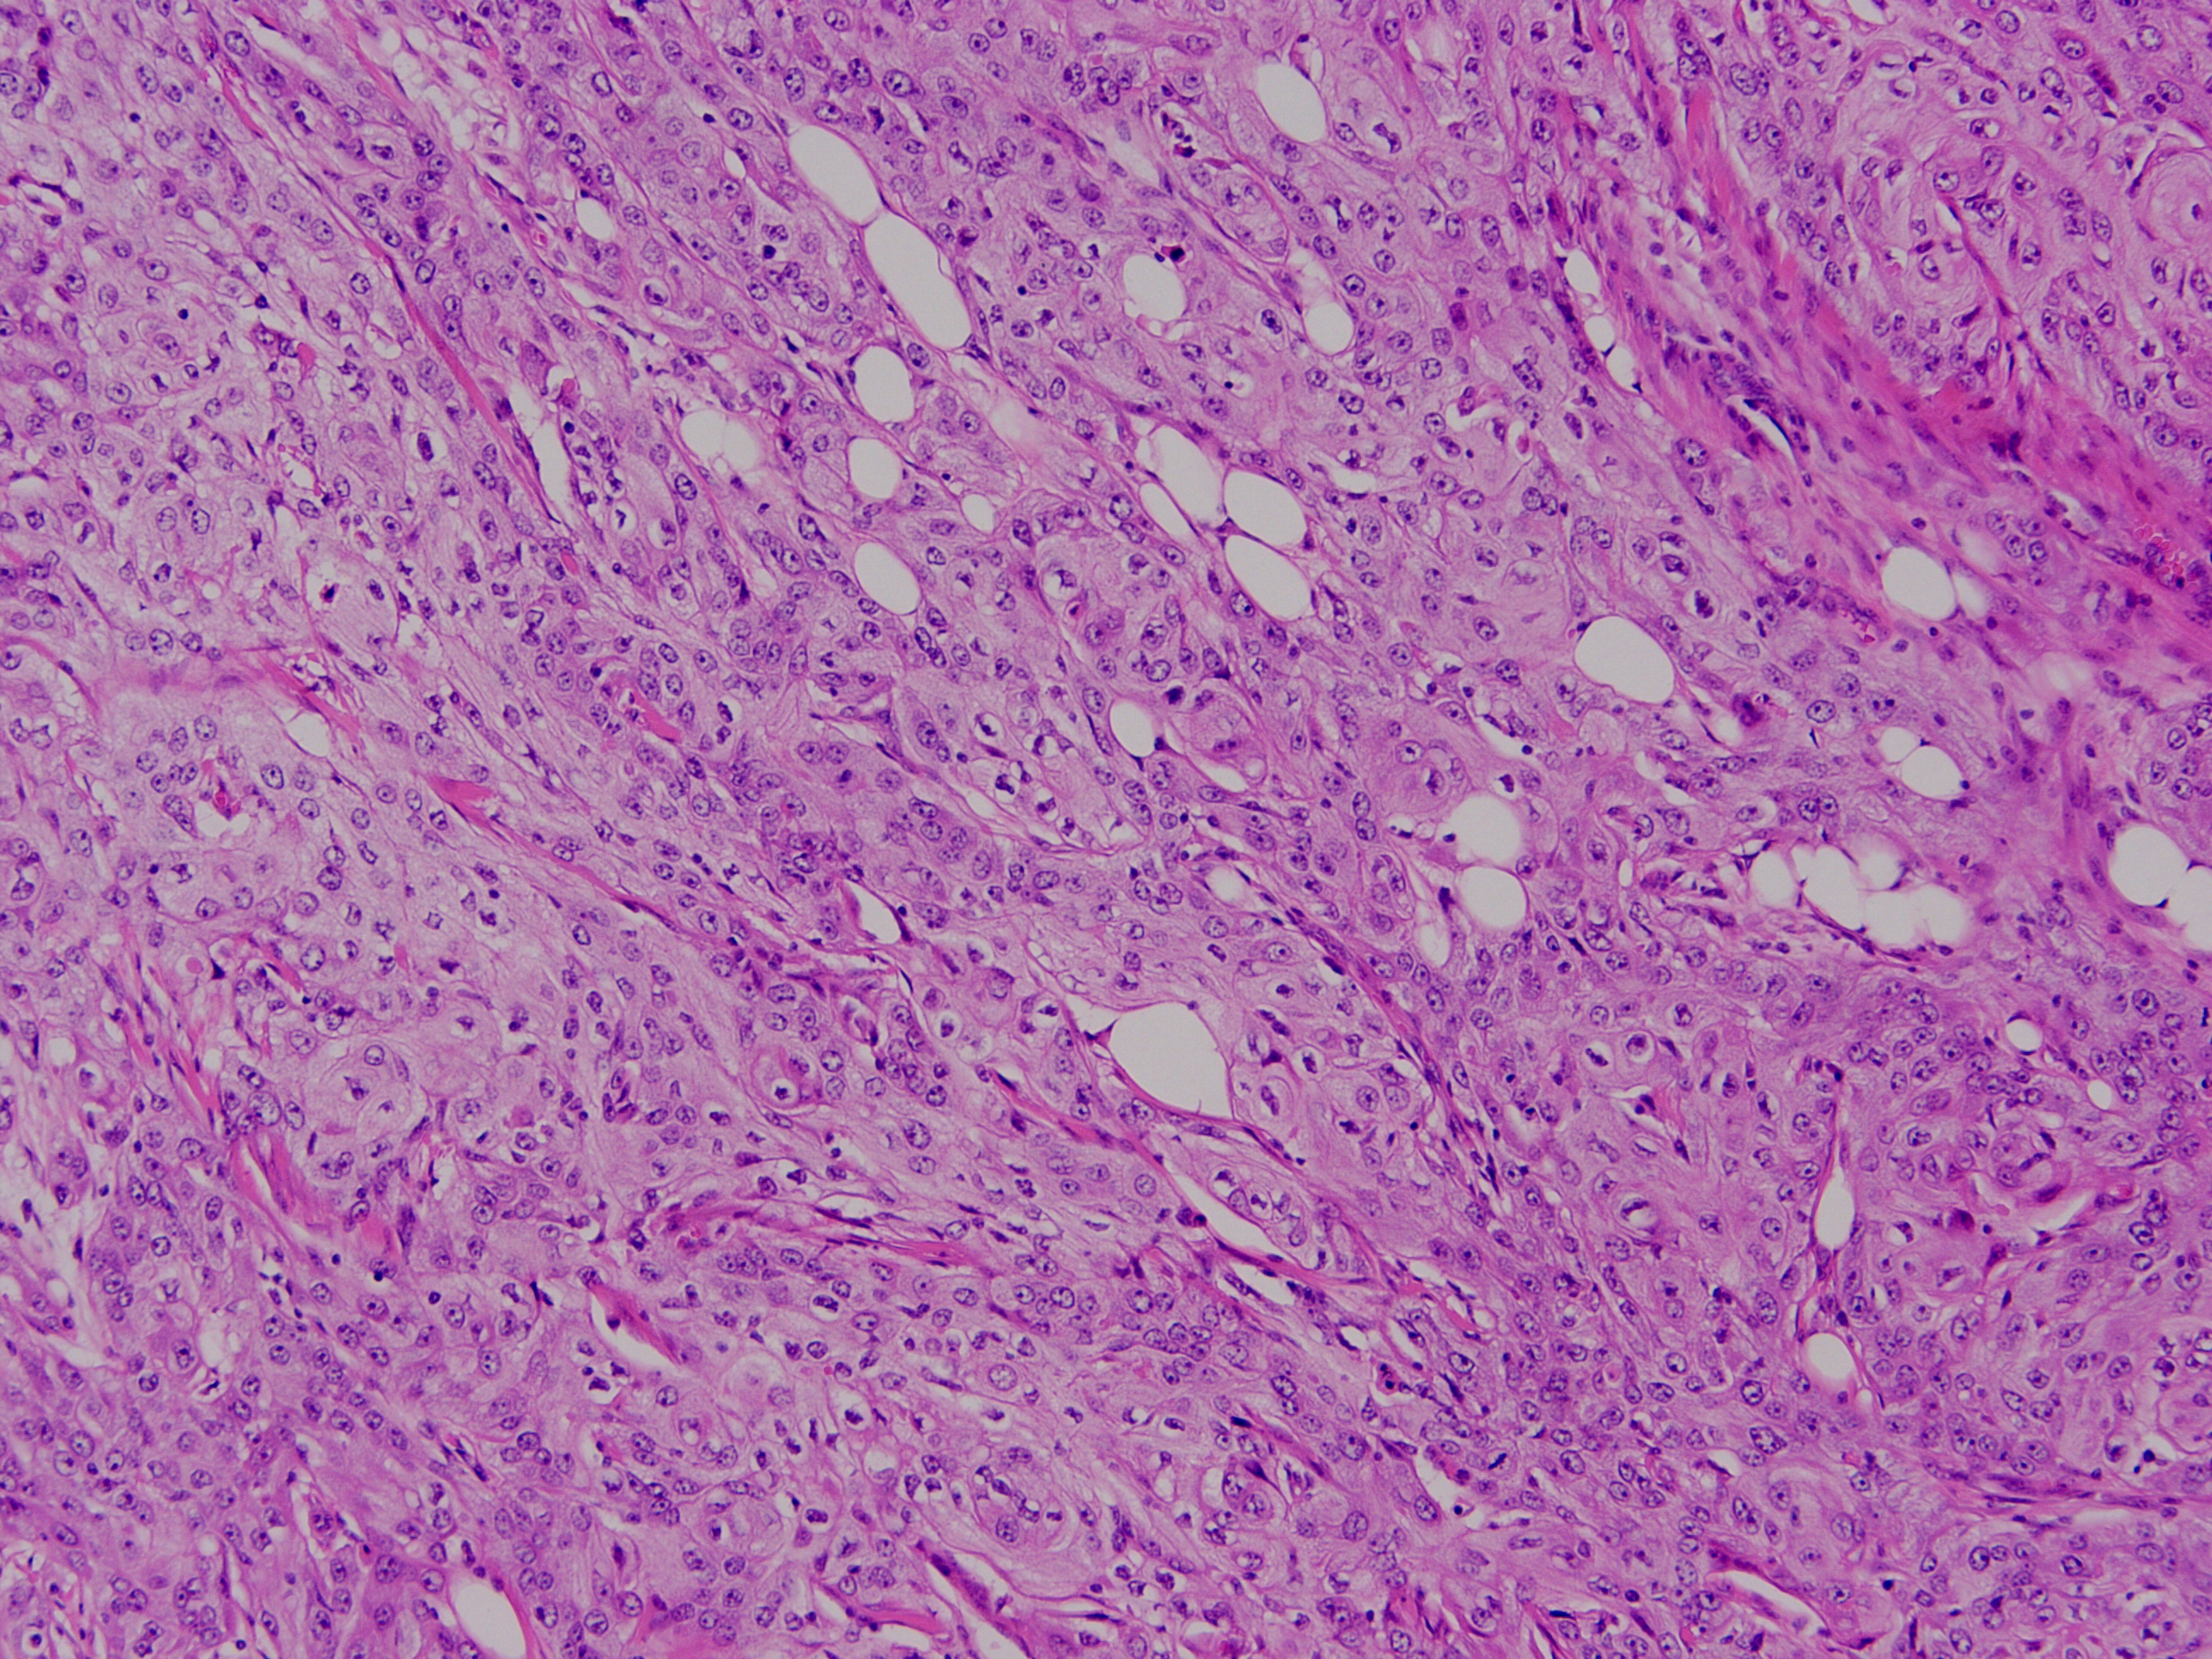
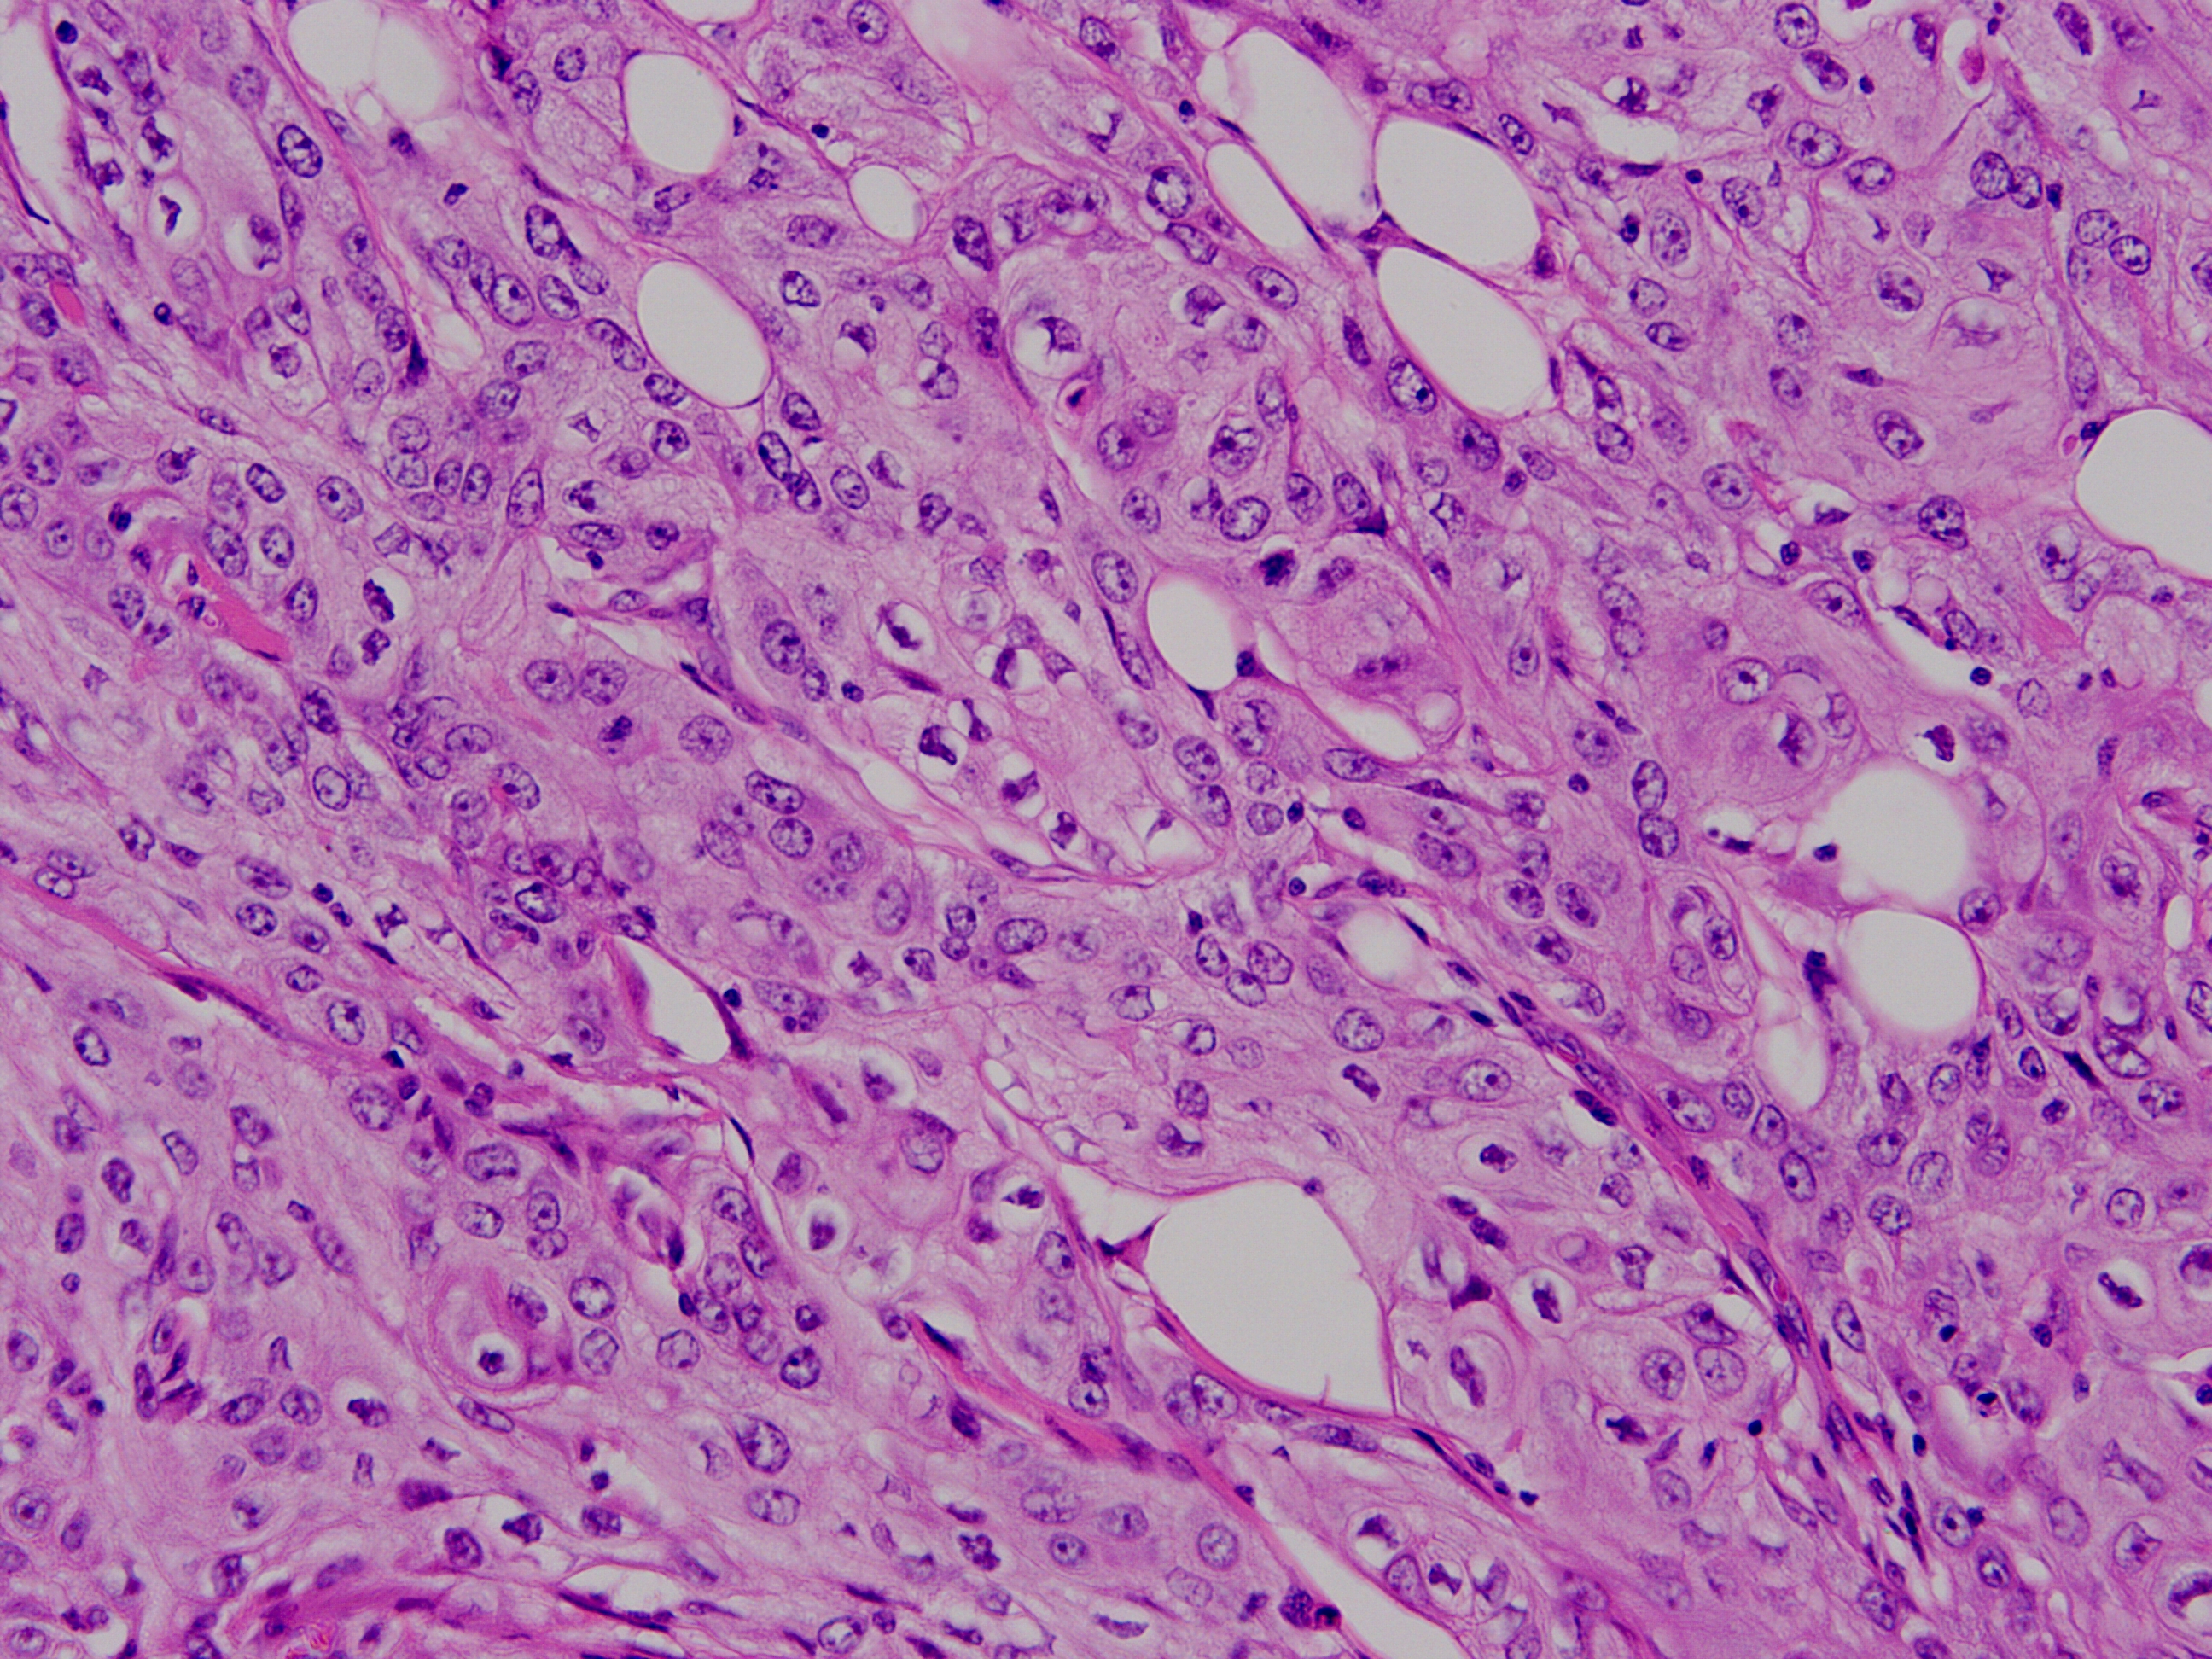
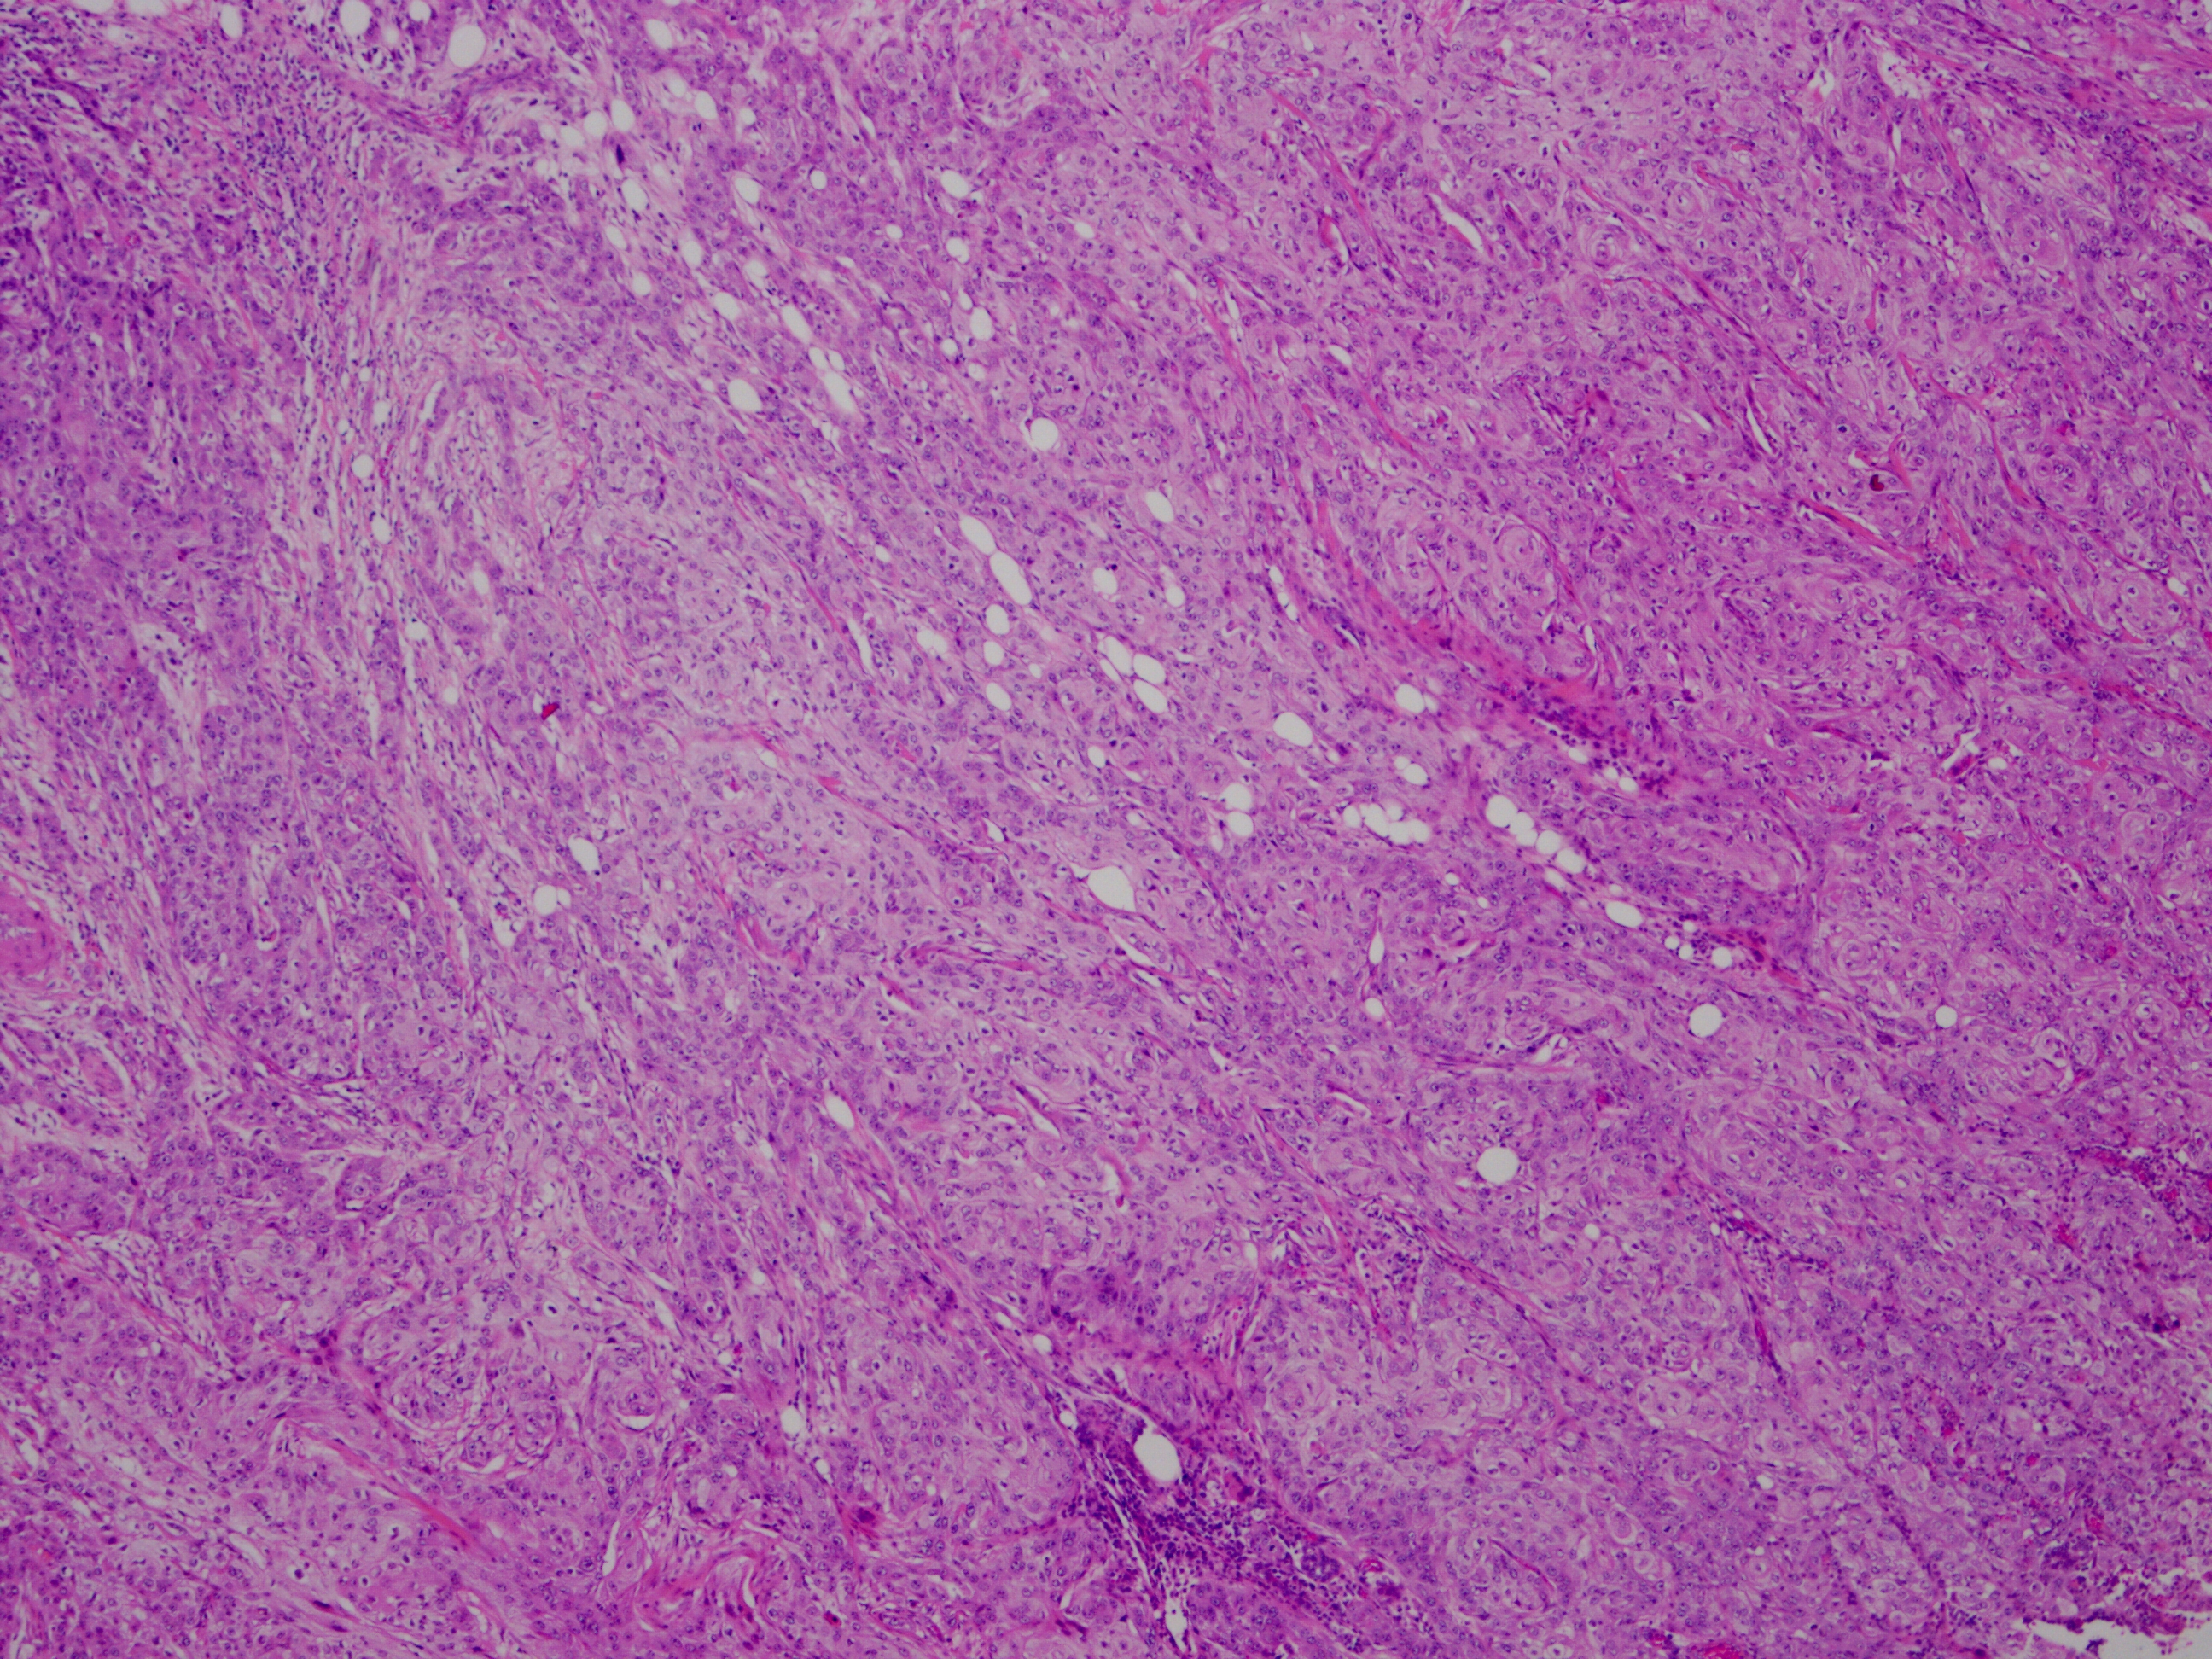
H&E-stained tissue from a patient who had surgery for a lesion of the mouth or throat. The photos show the core of the tumor with objectives of 10×, 20× and 4×, in that order.
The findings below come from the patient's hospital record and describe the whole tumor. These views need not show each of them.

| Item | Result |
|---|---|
| Diagnosis | squamous cell carcinoma |
| Tumor differentiation | moderately differentiated |
| Intravascular tumor emboli | not noted |
| Perineural invasion | noted |
| Lymph node metastasis | not noted |
| Resection margin | clear of tumor |